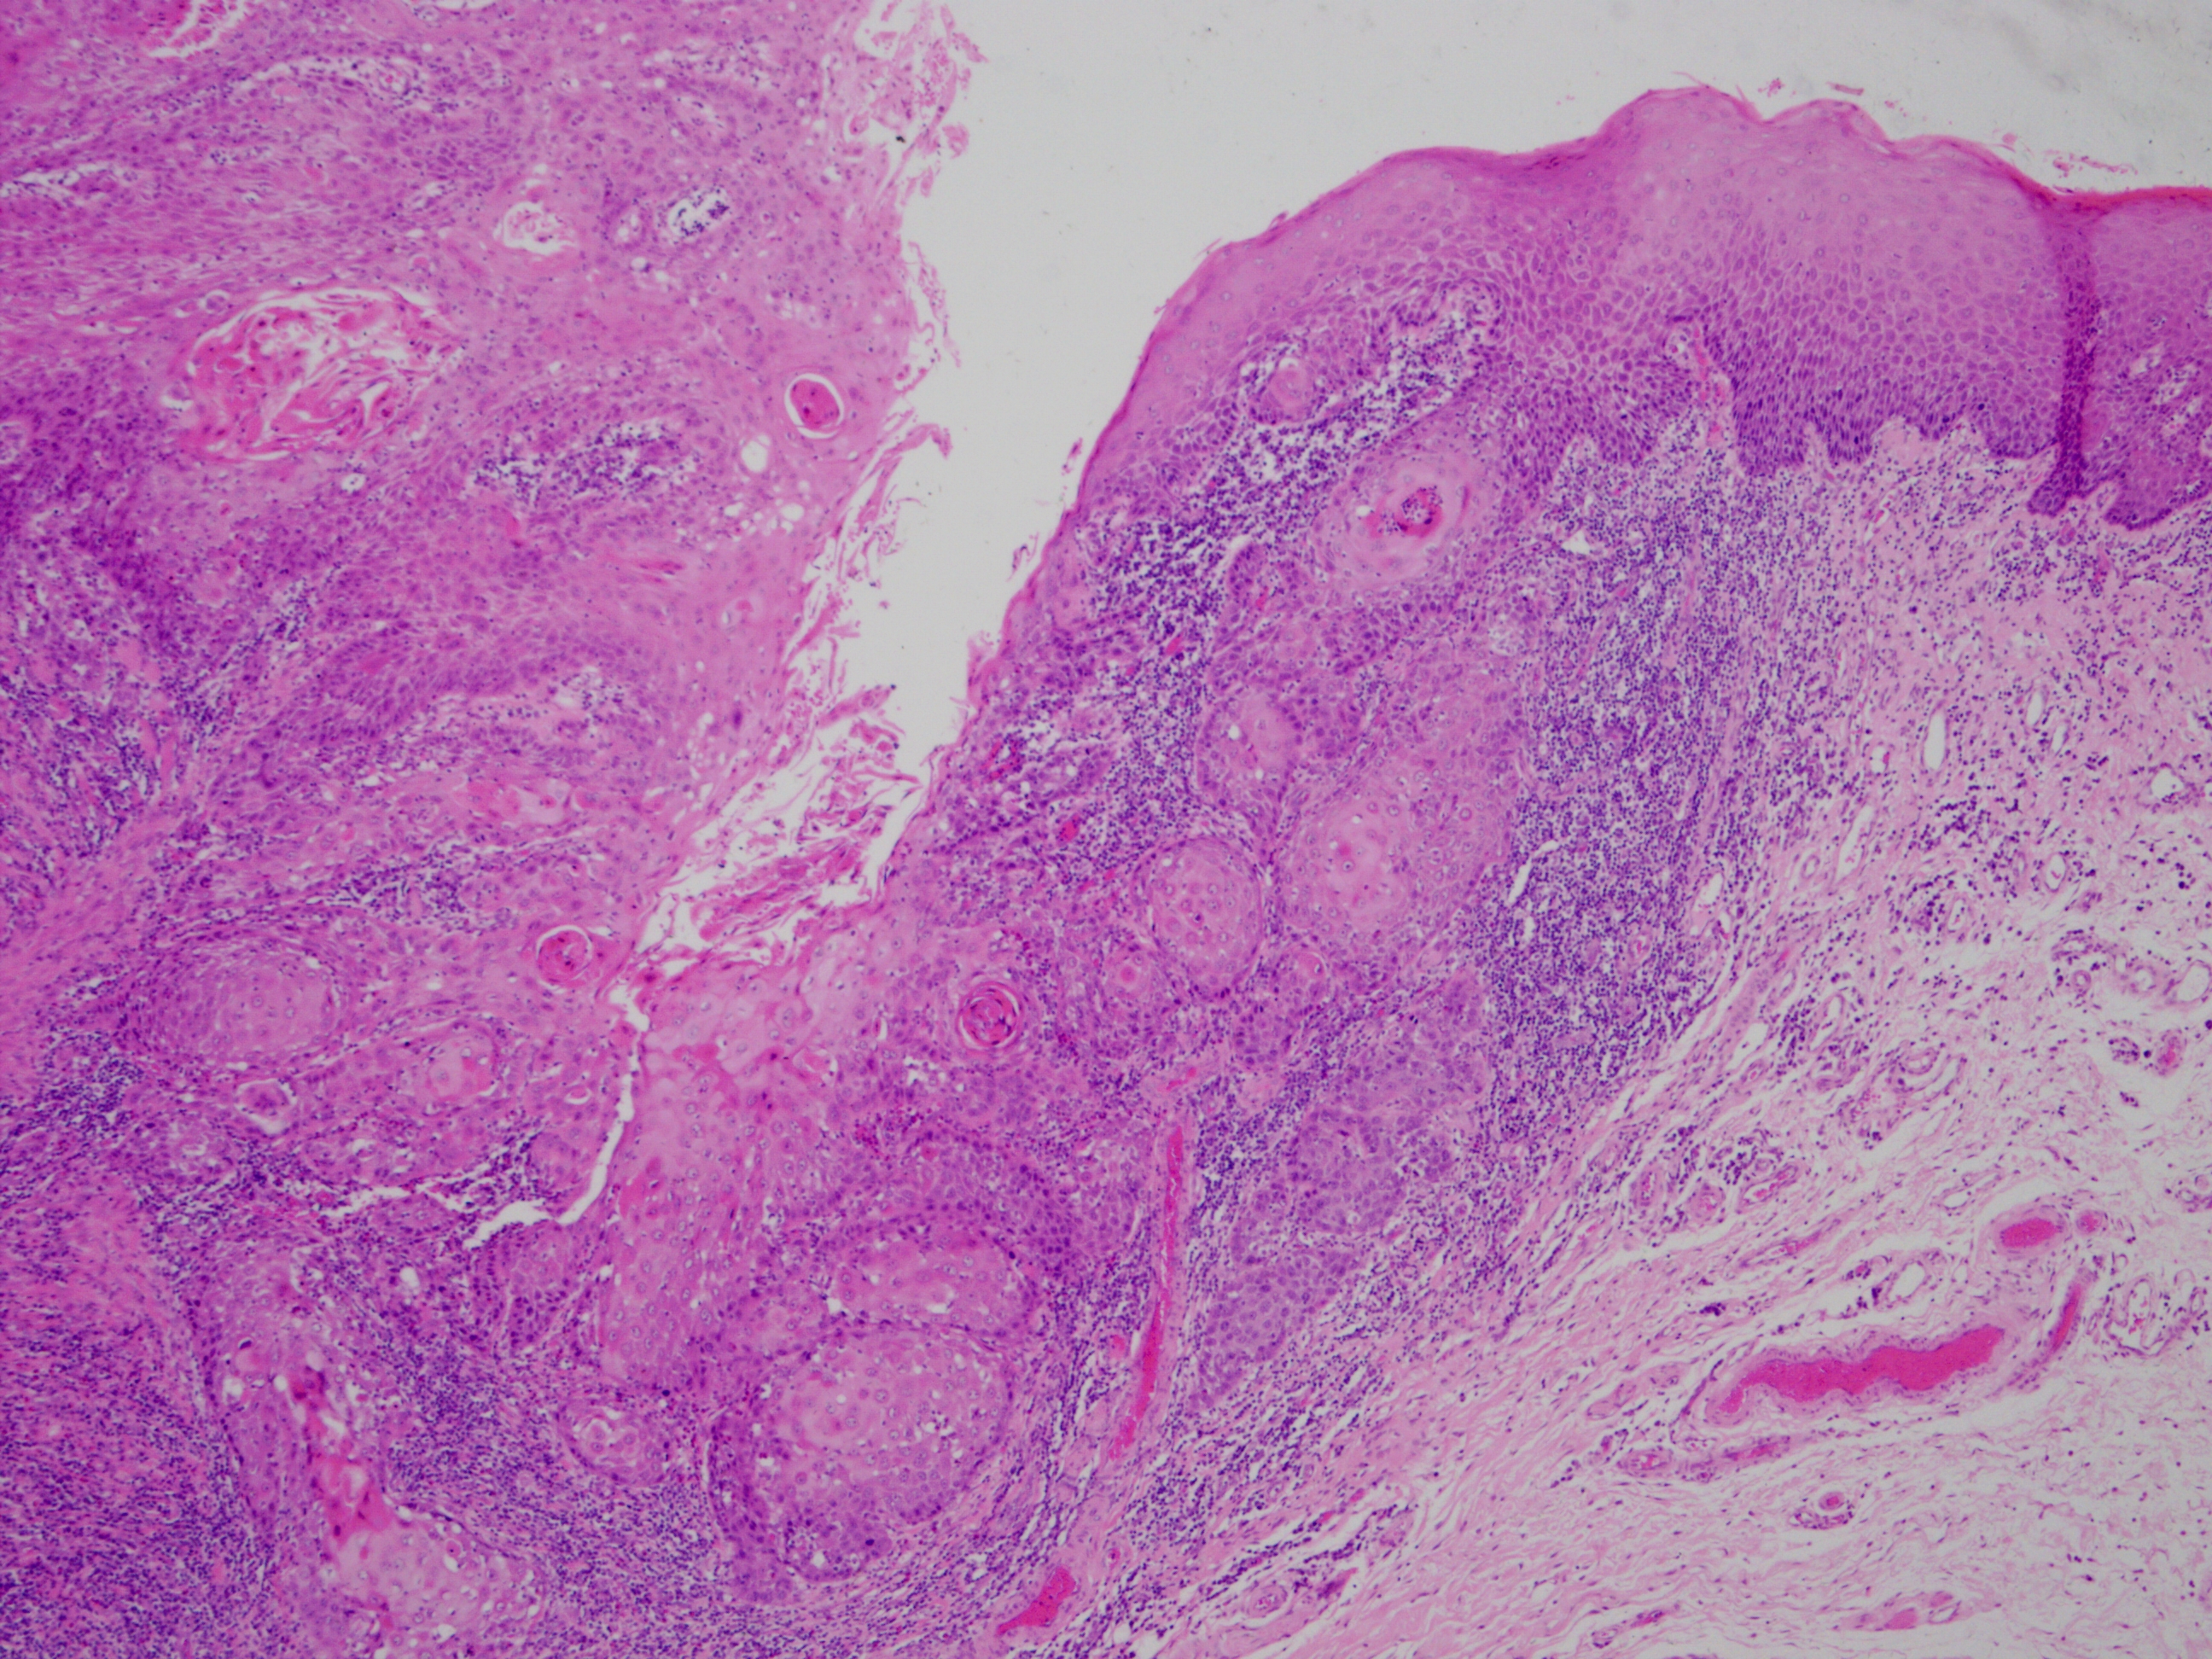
(H&E, ×40)
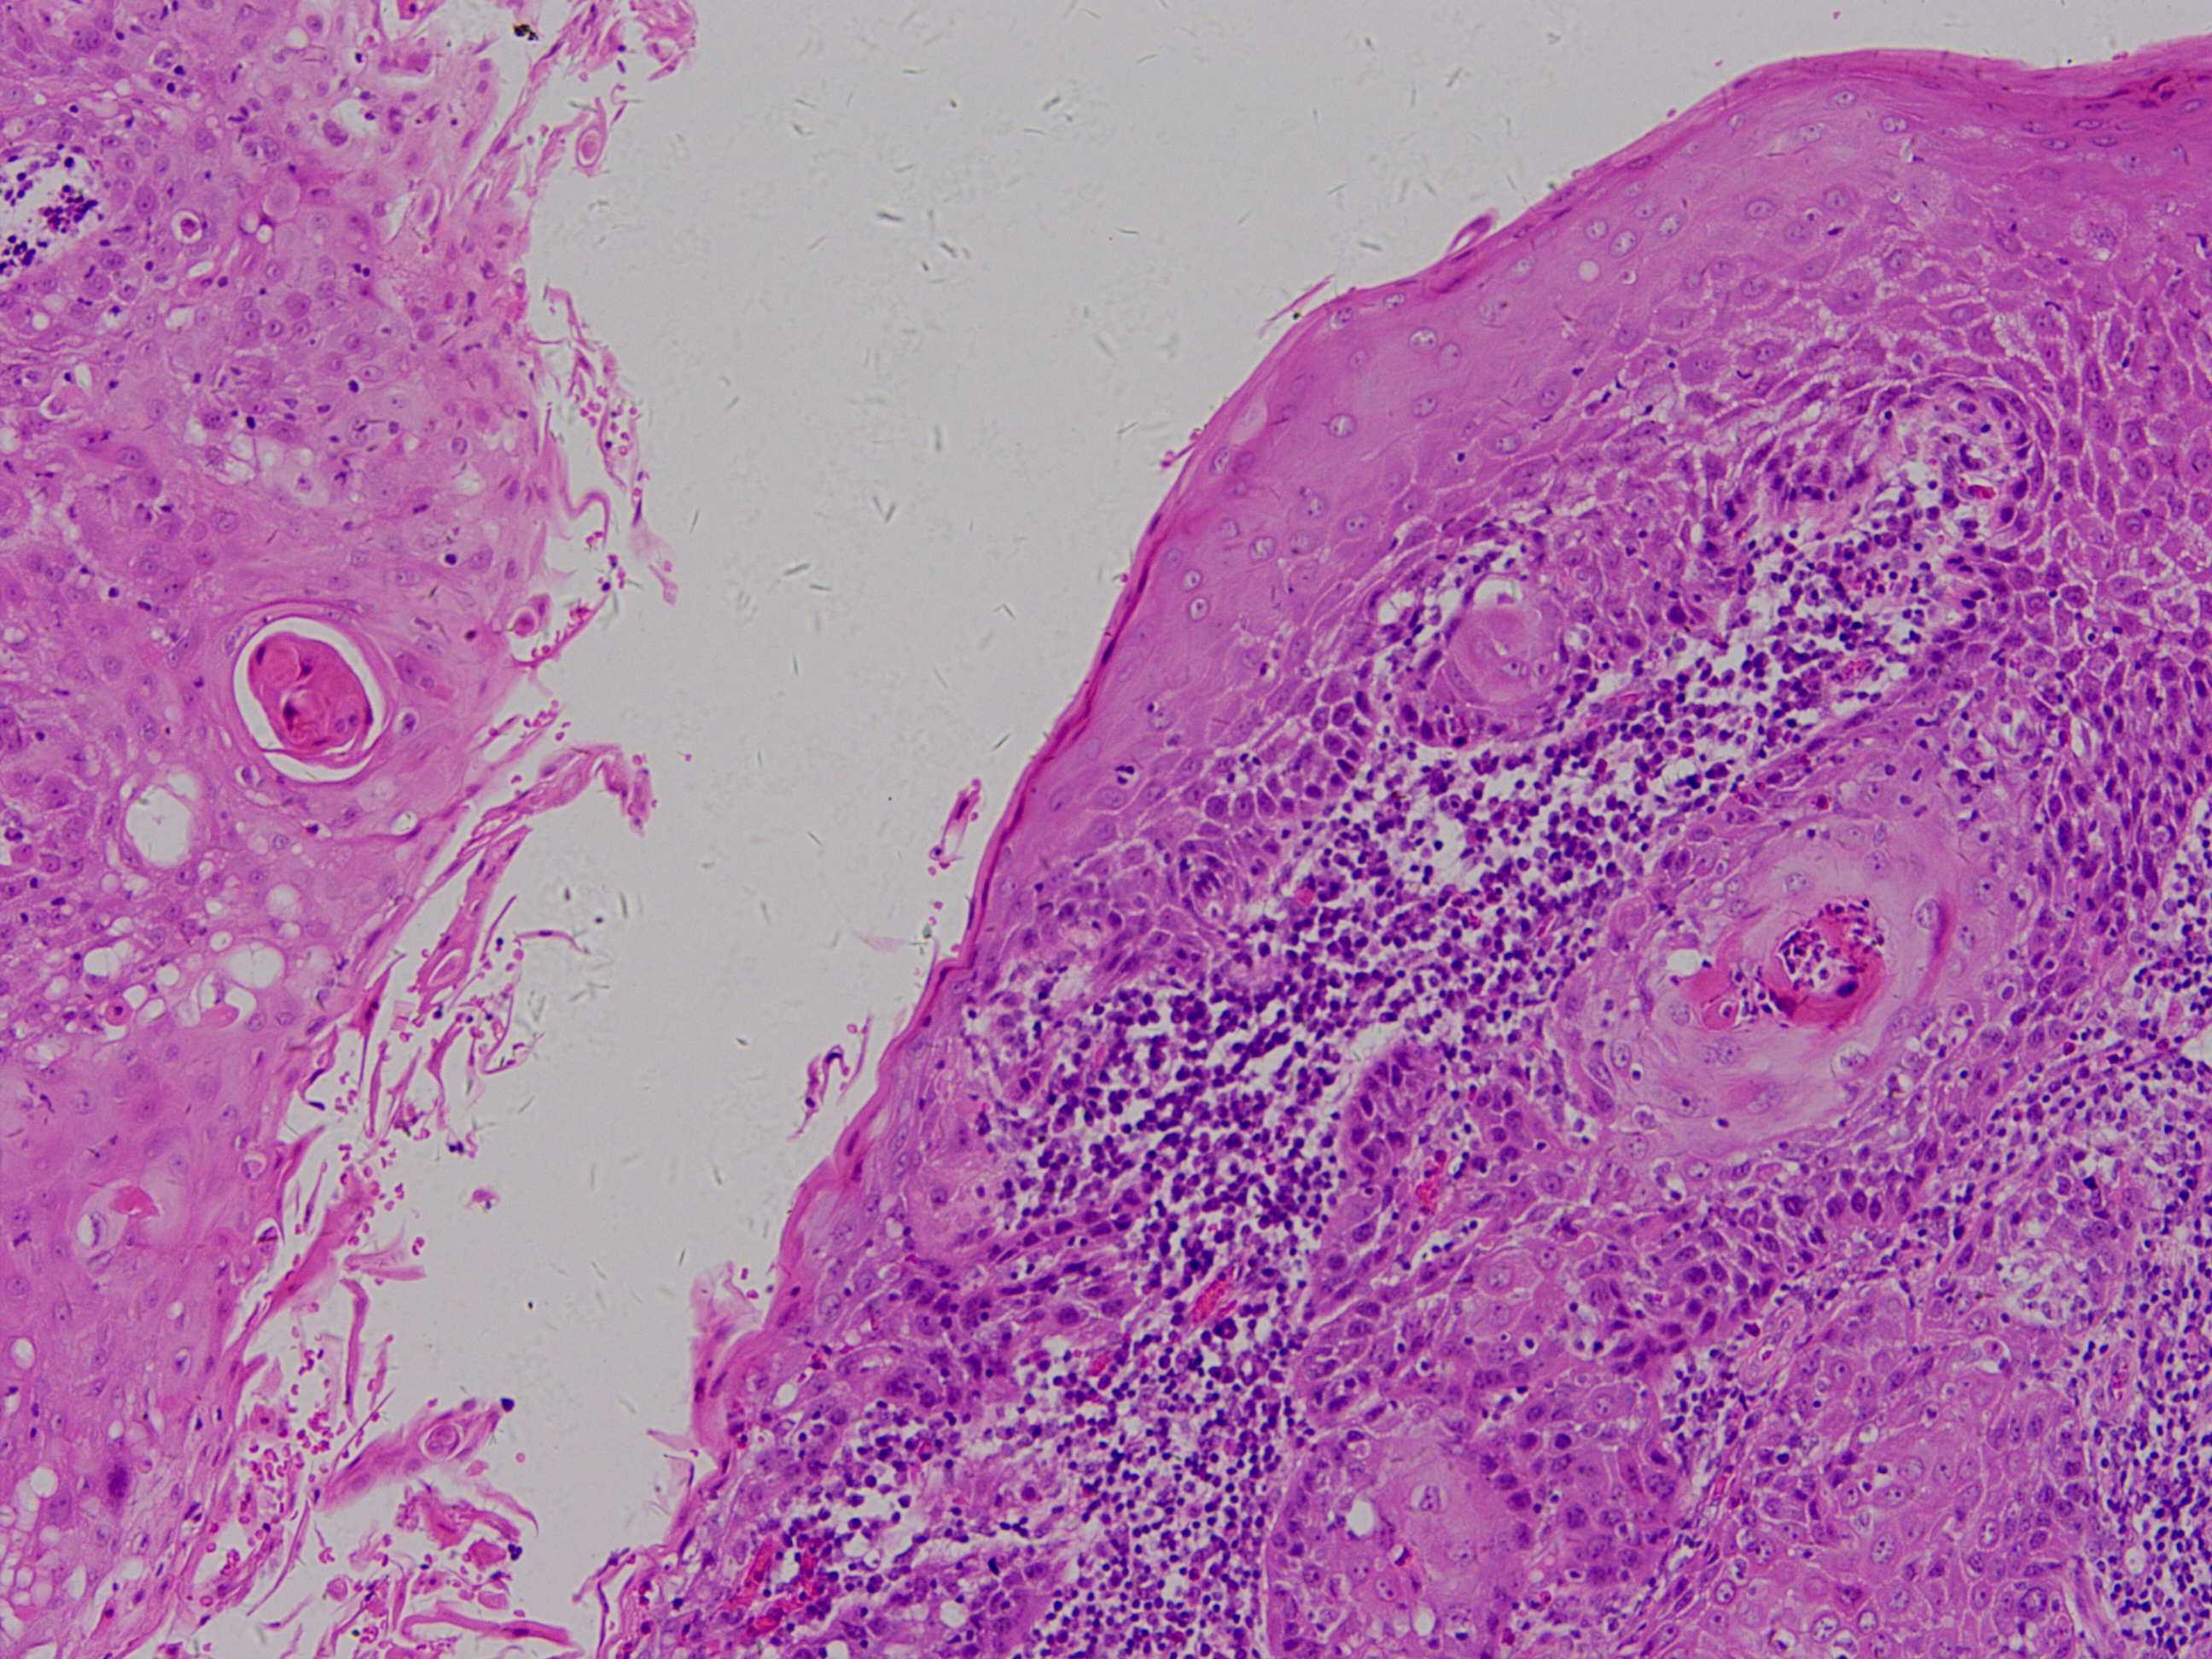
(H&E, ×100)
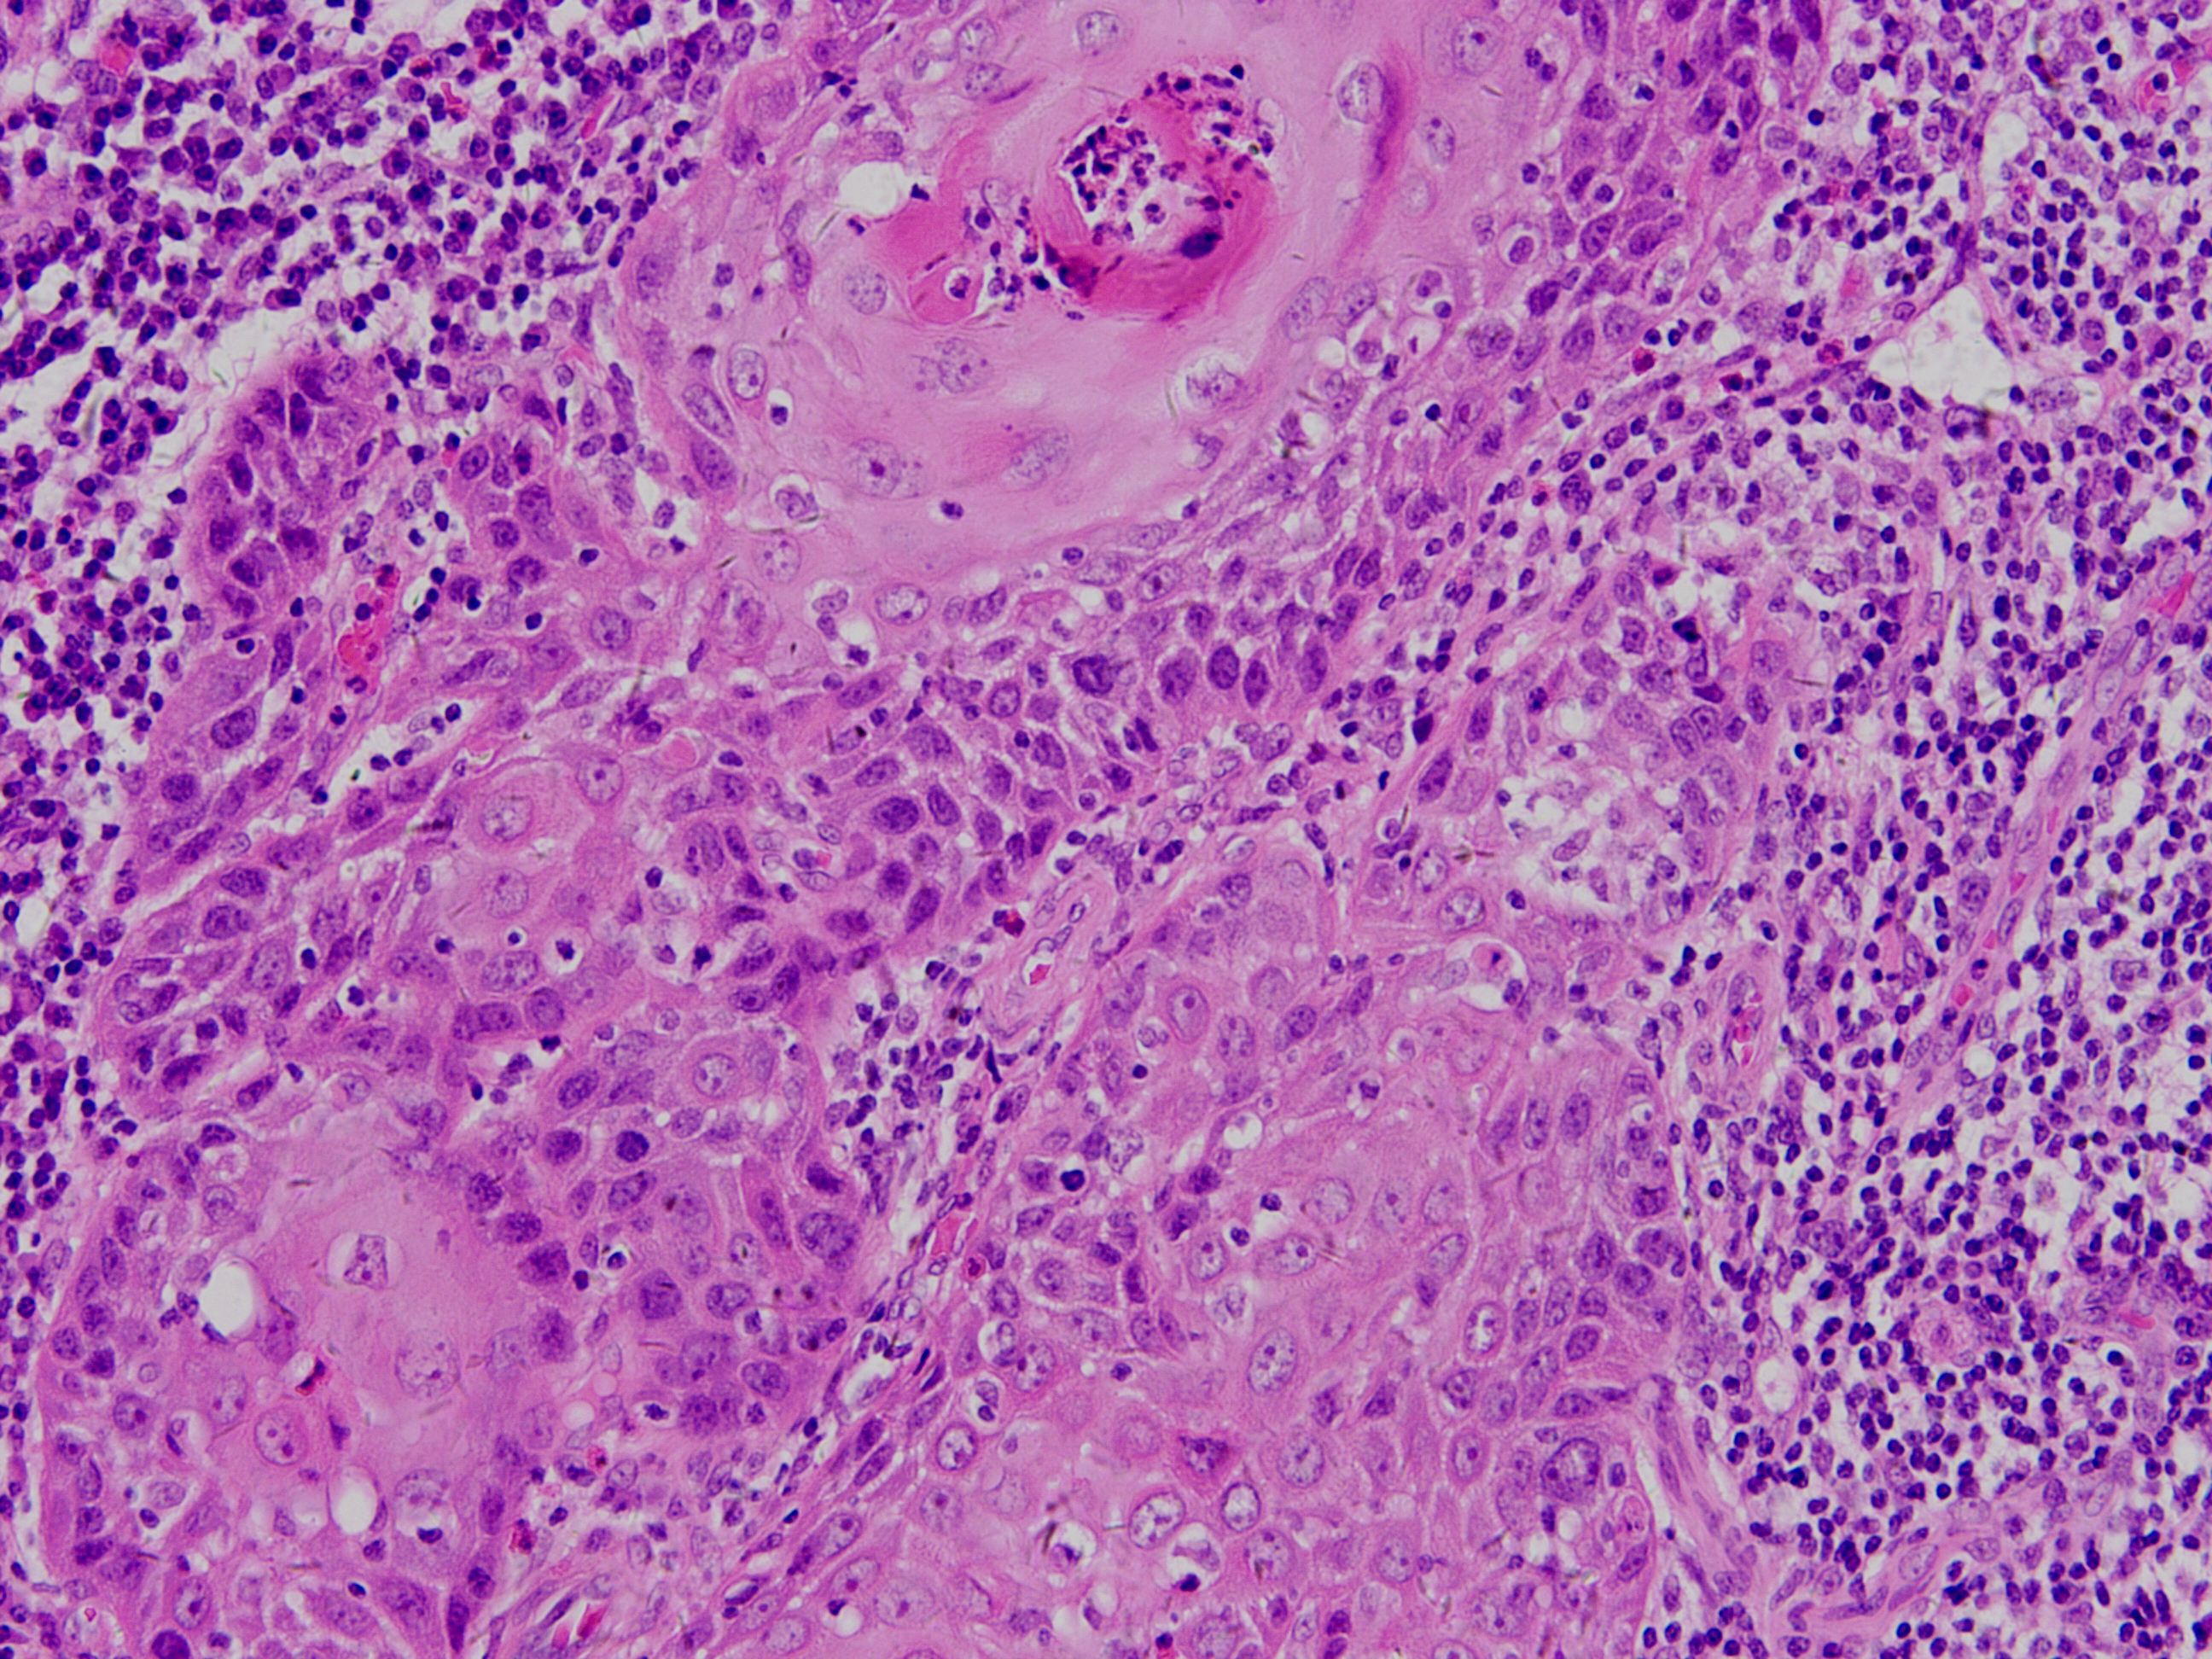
(H&E, ×200)
Paraffin section from the oropharynx or palate, H&E: three views of one area from the tumor.
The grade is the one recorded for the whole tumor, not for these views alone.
The tumor was diagnosed as squamous cell carcinoma, moderately differentiated.